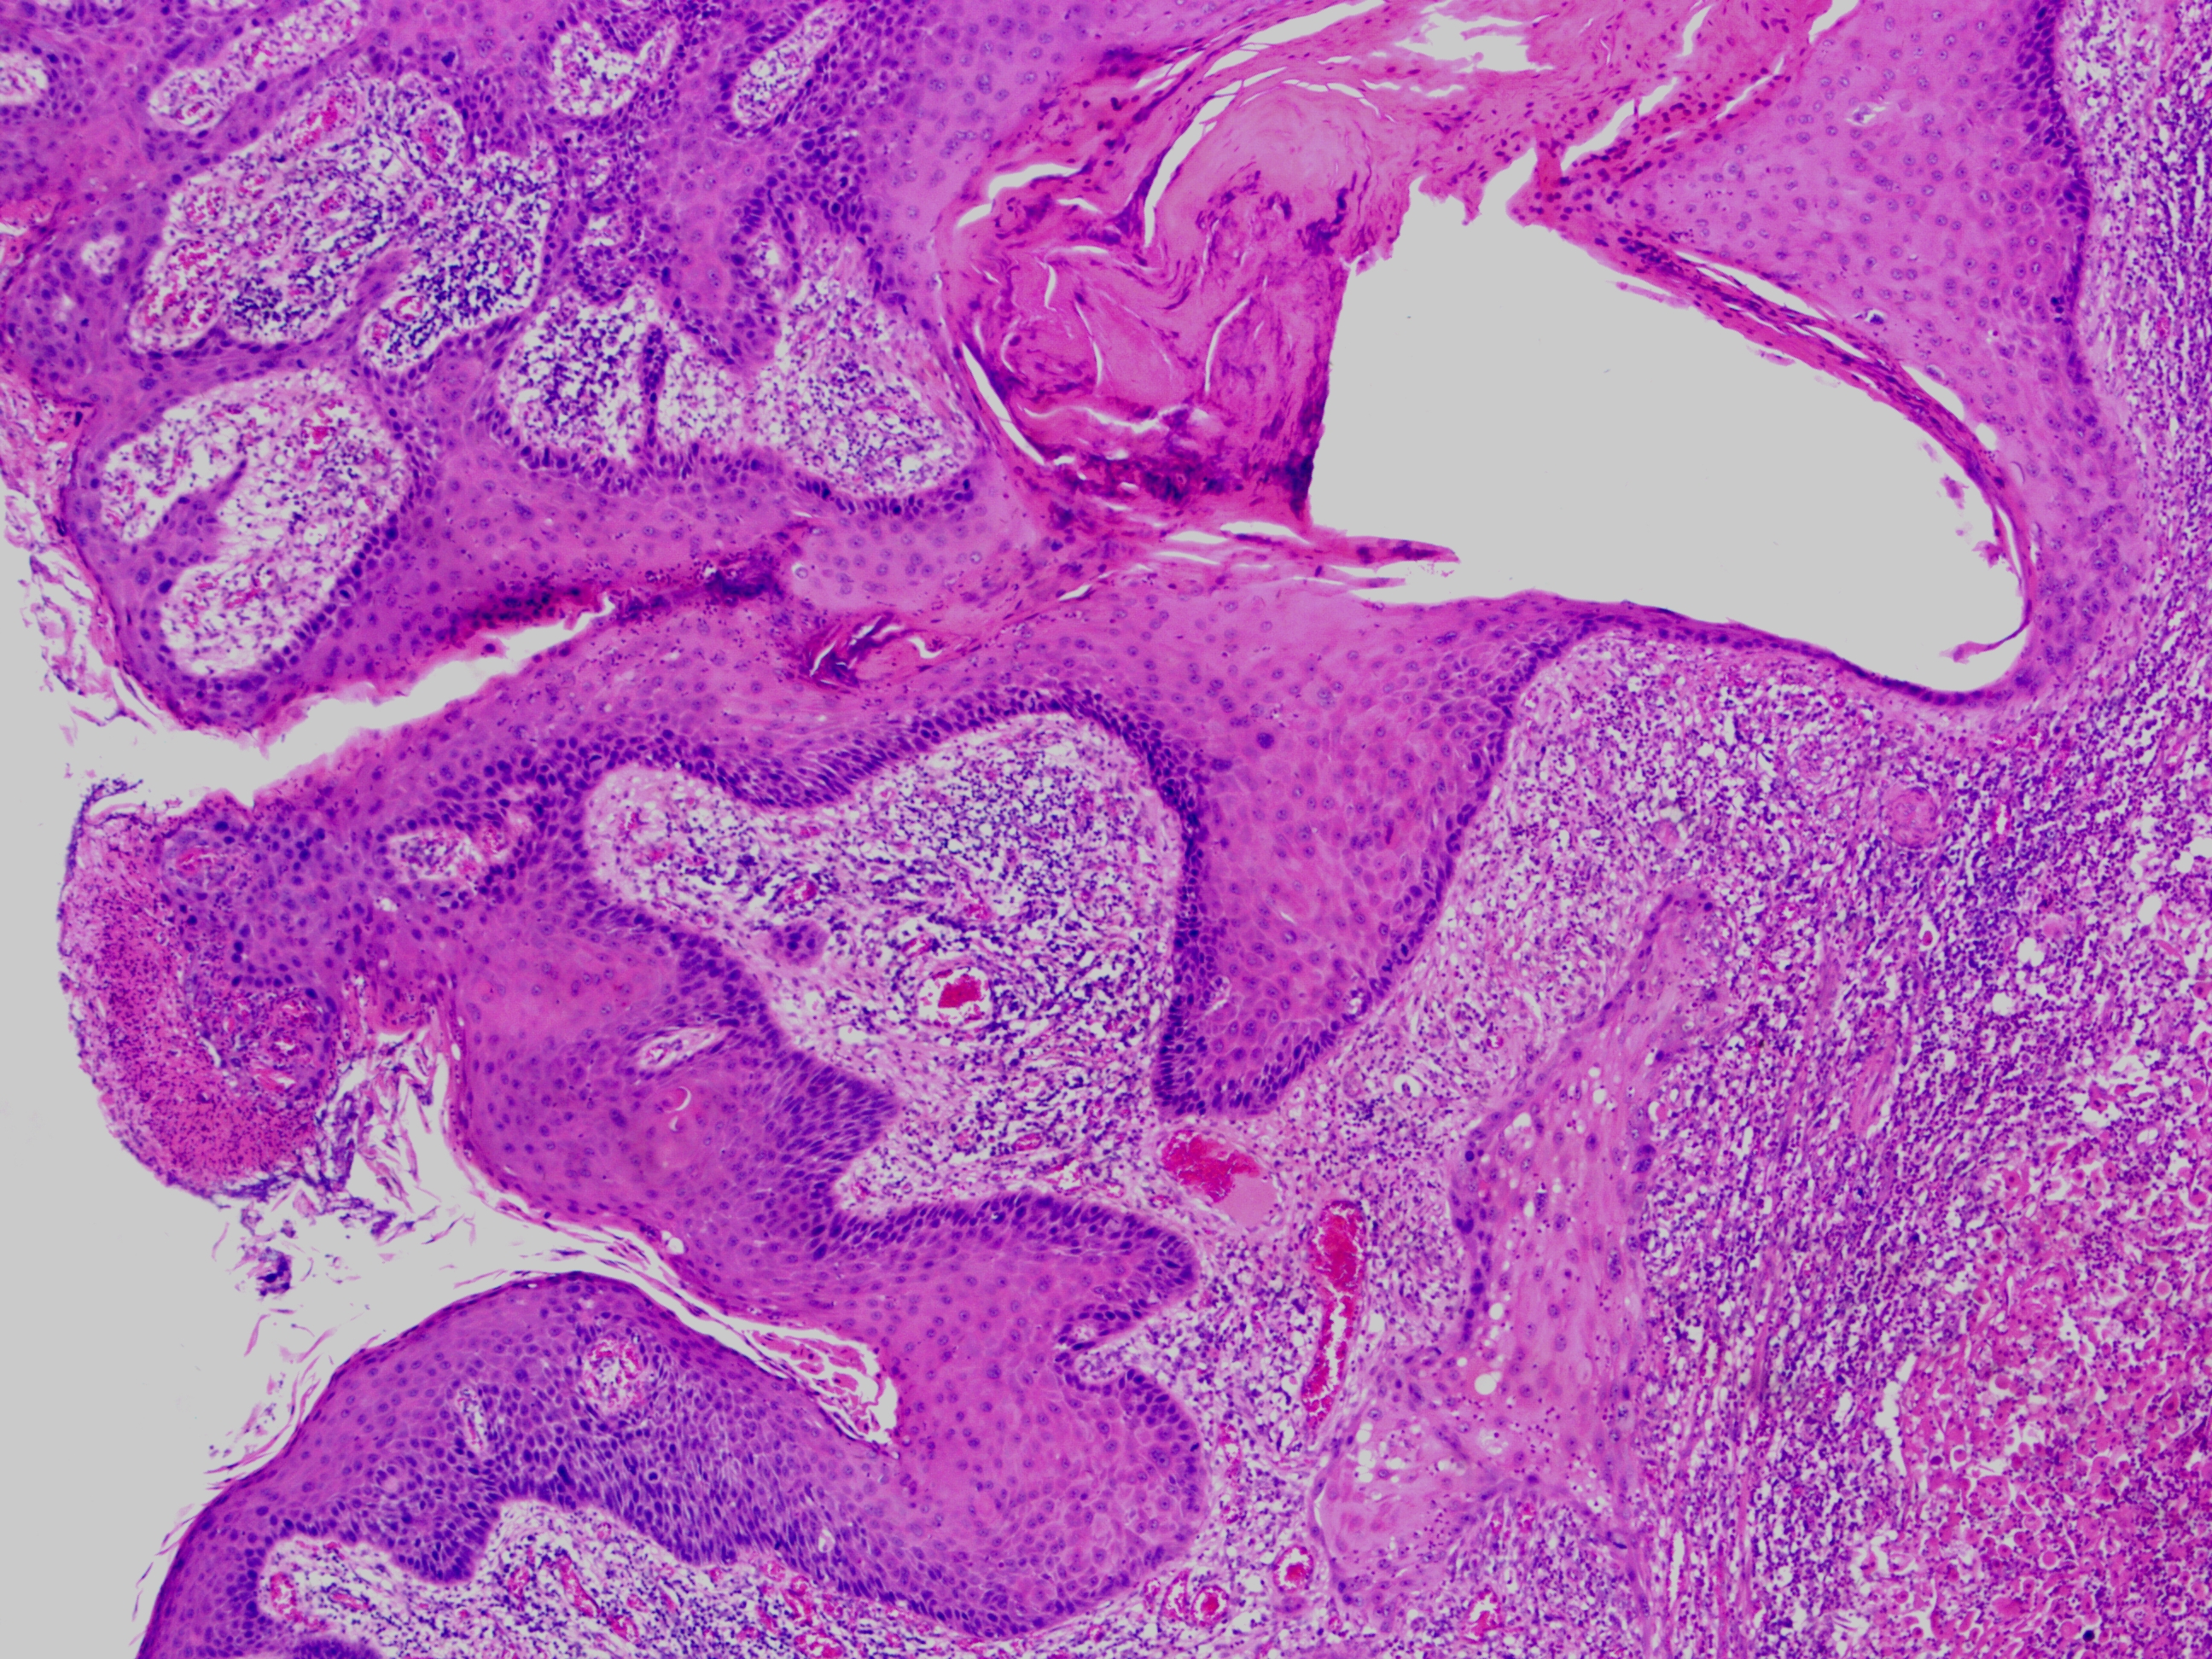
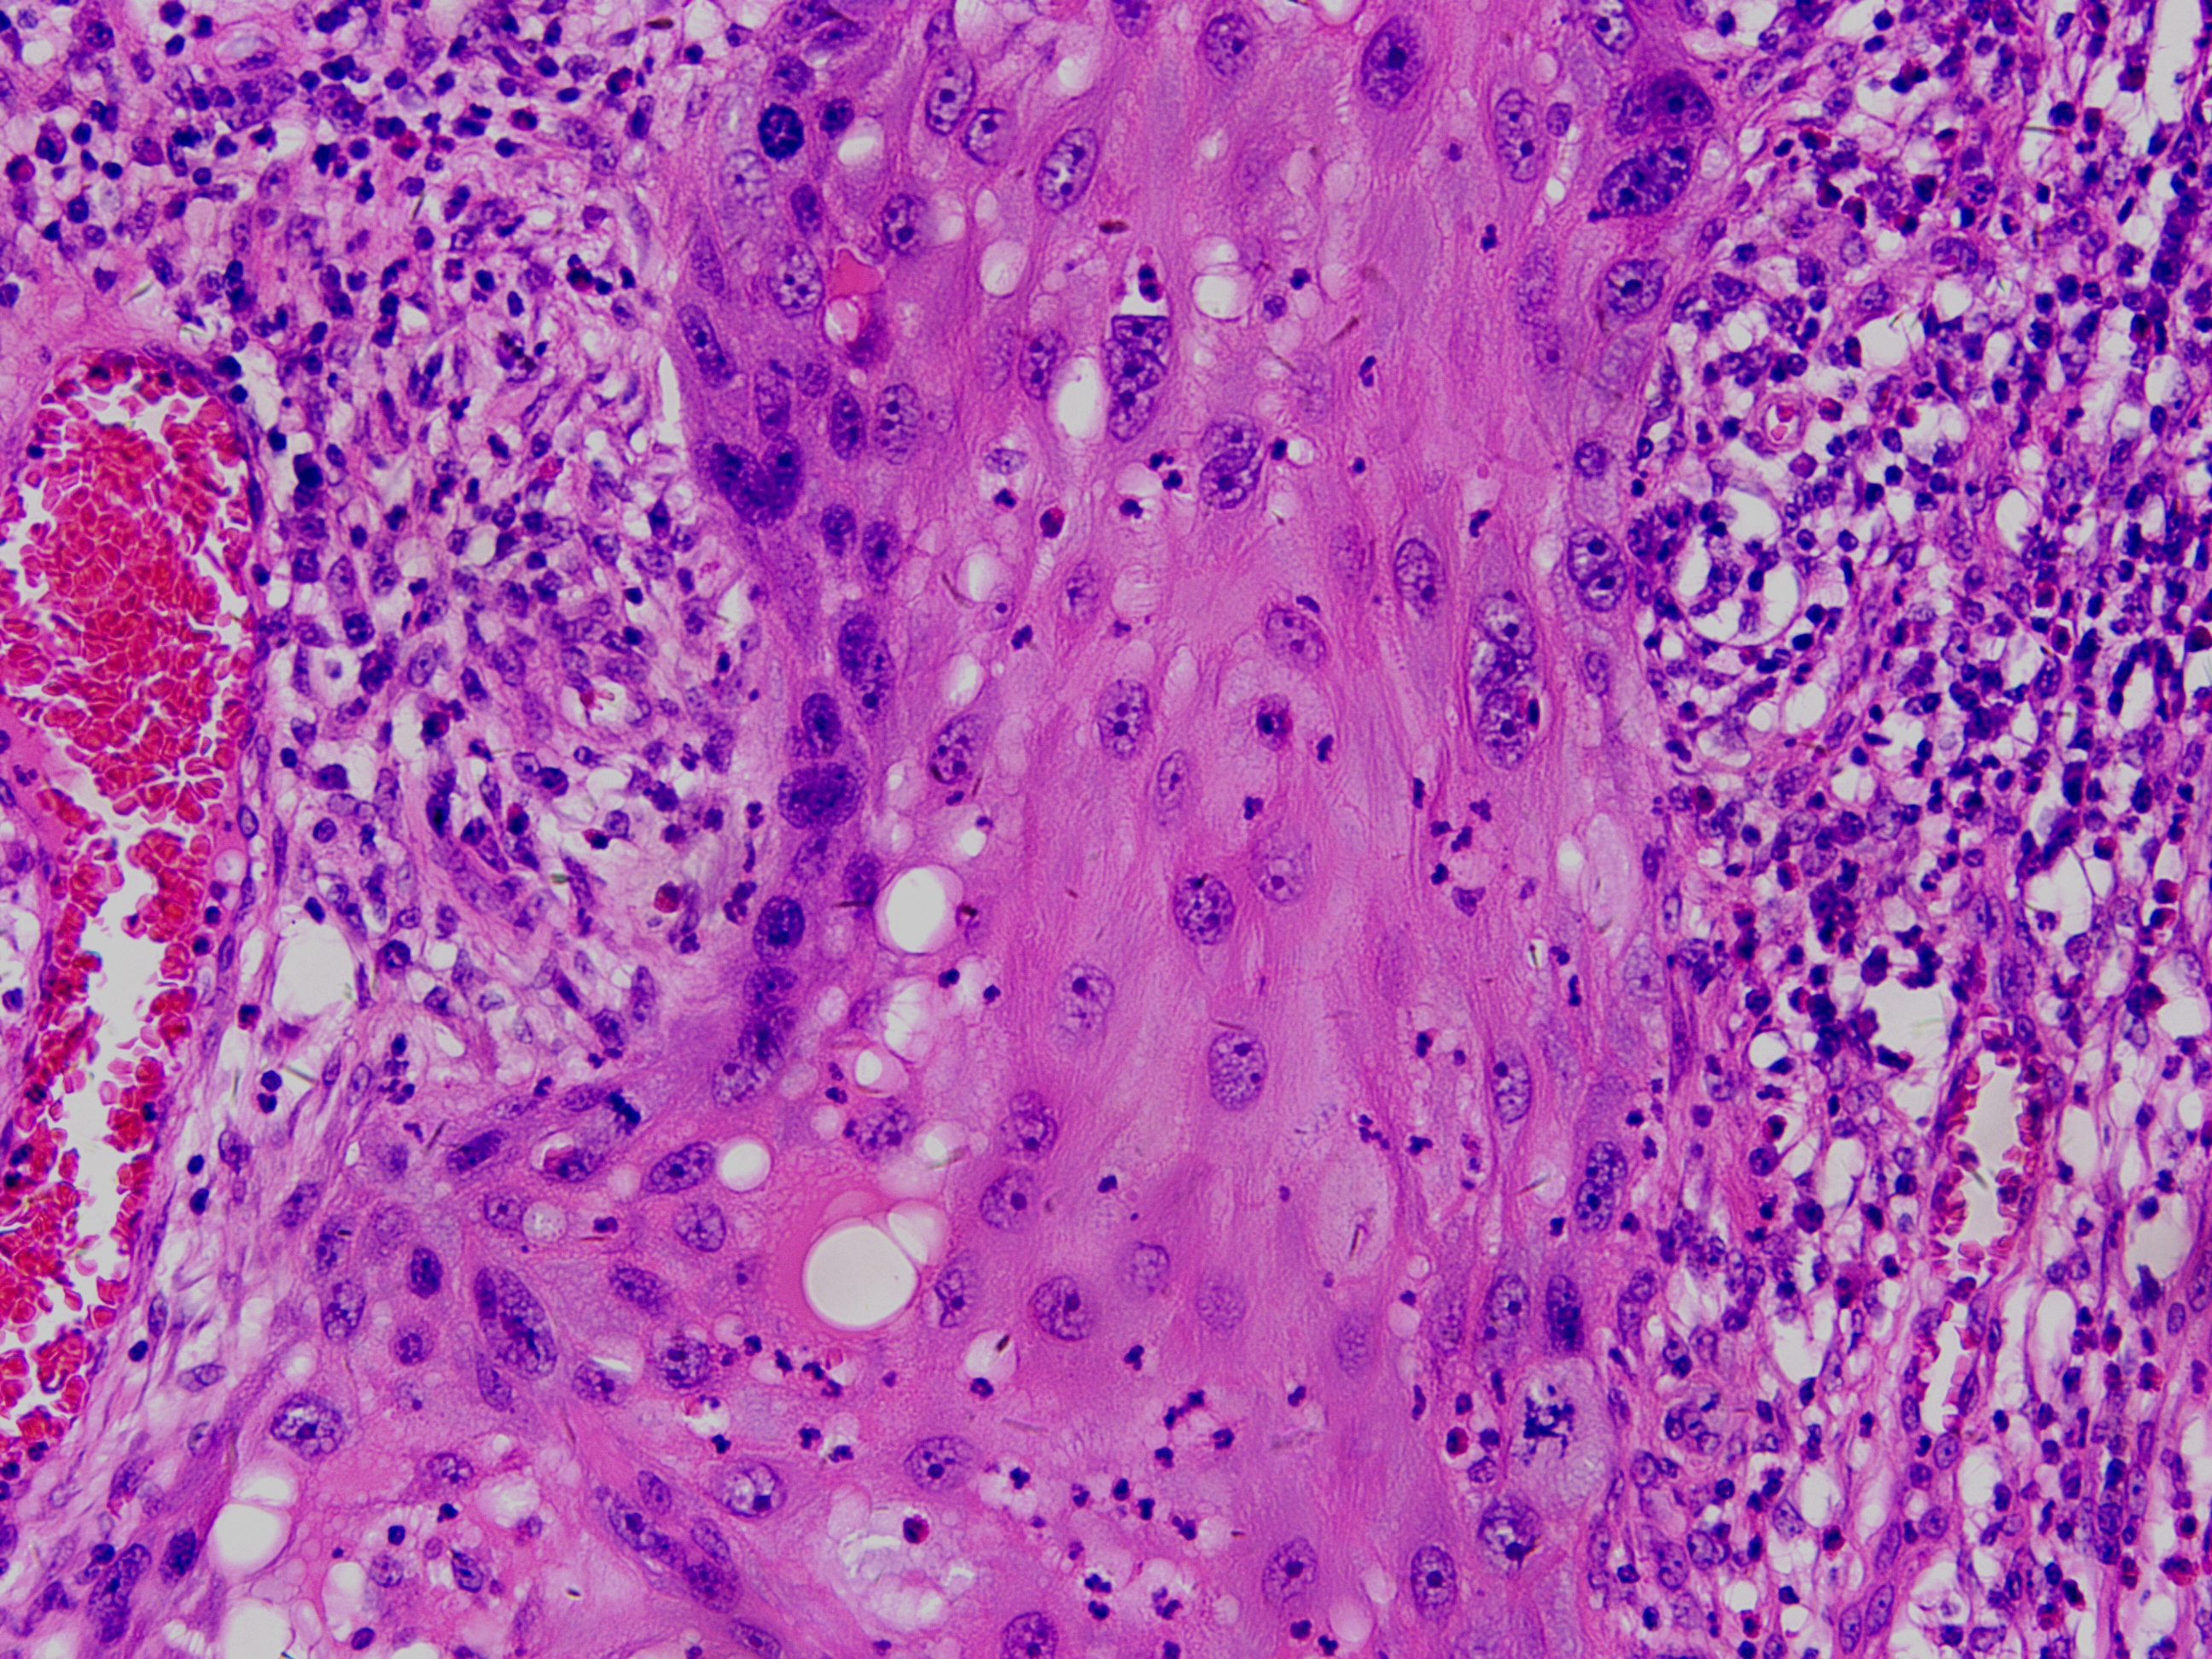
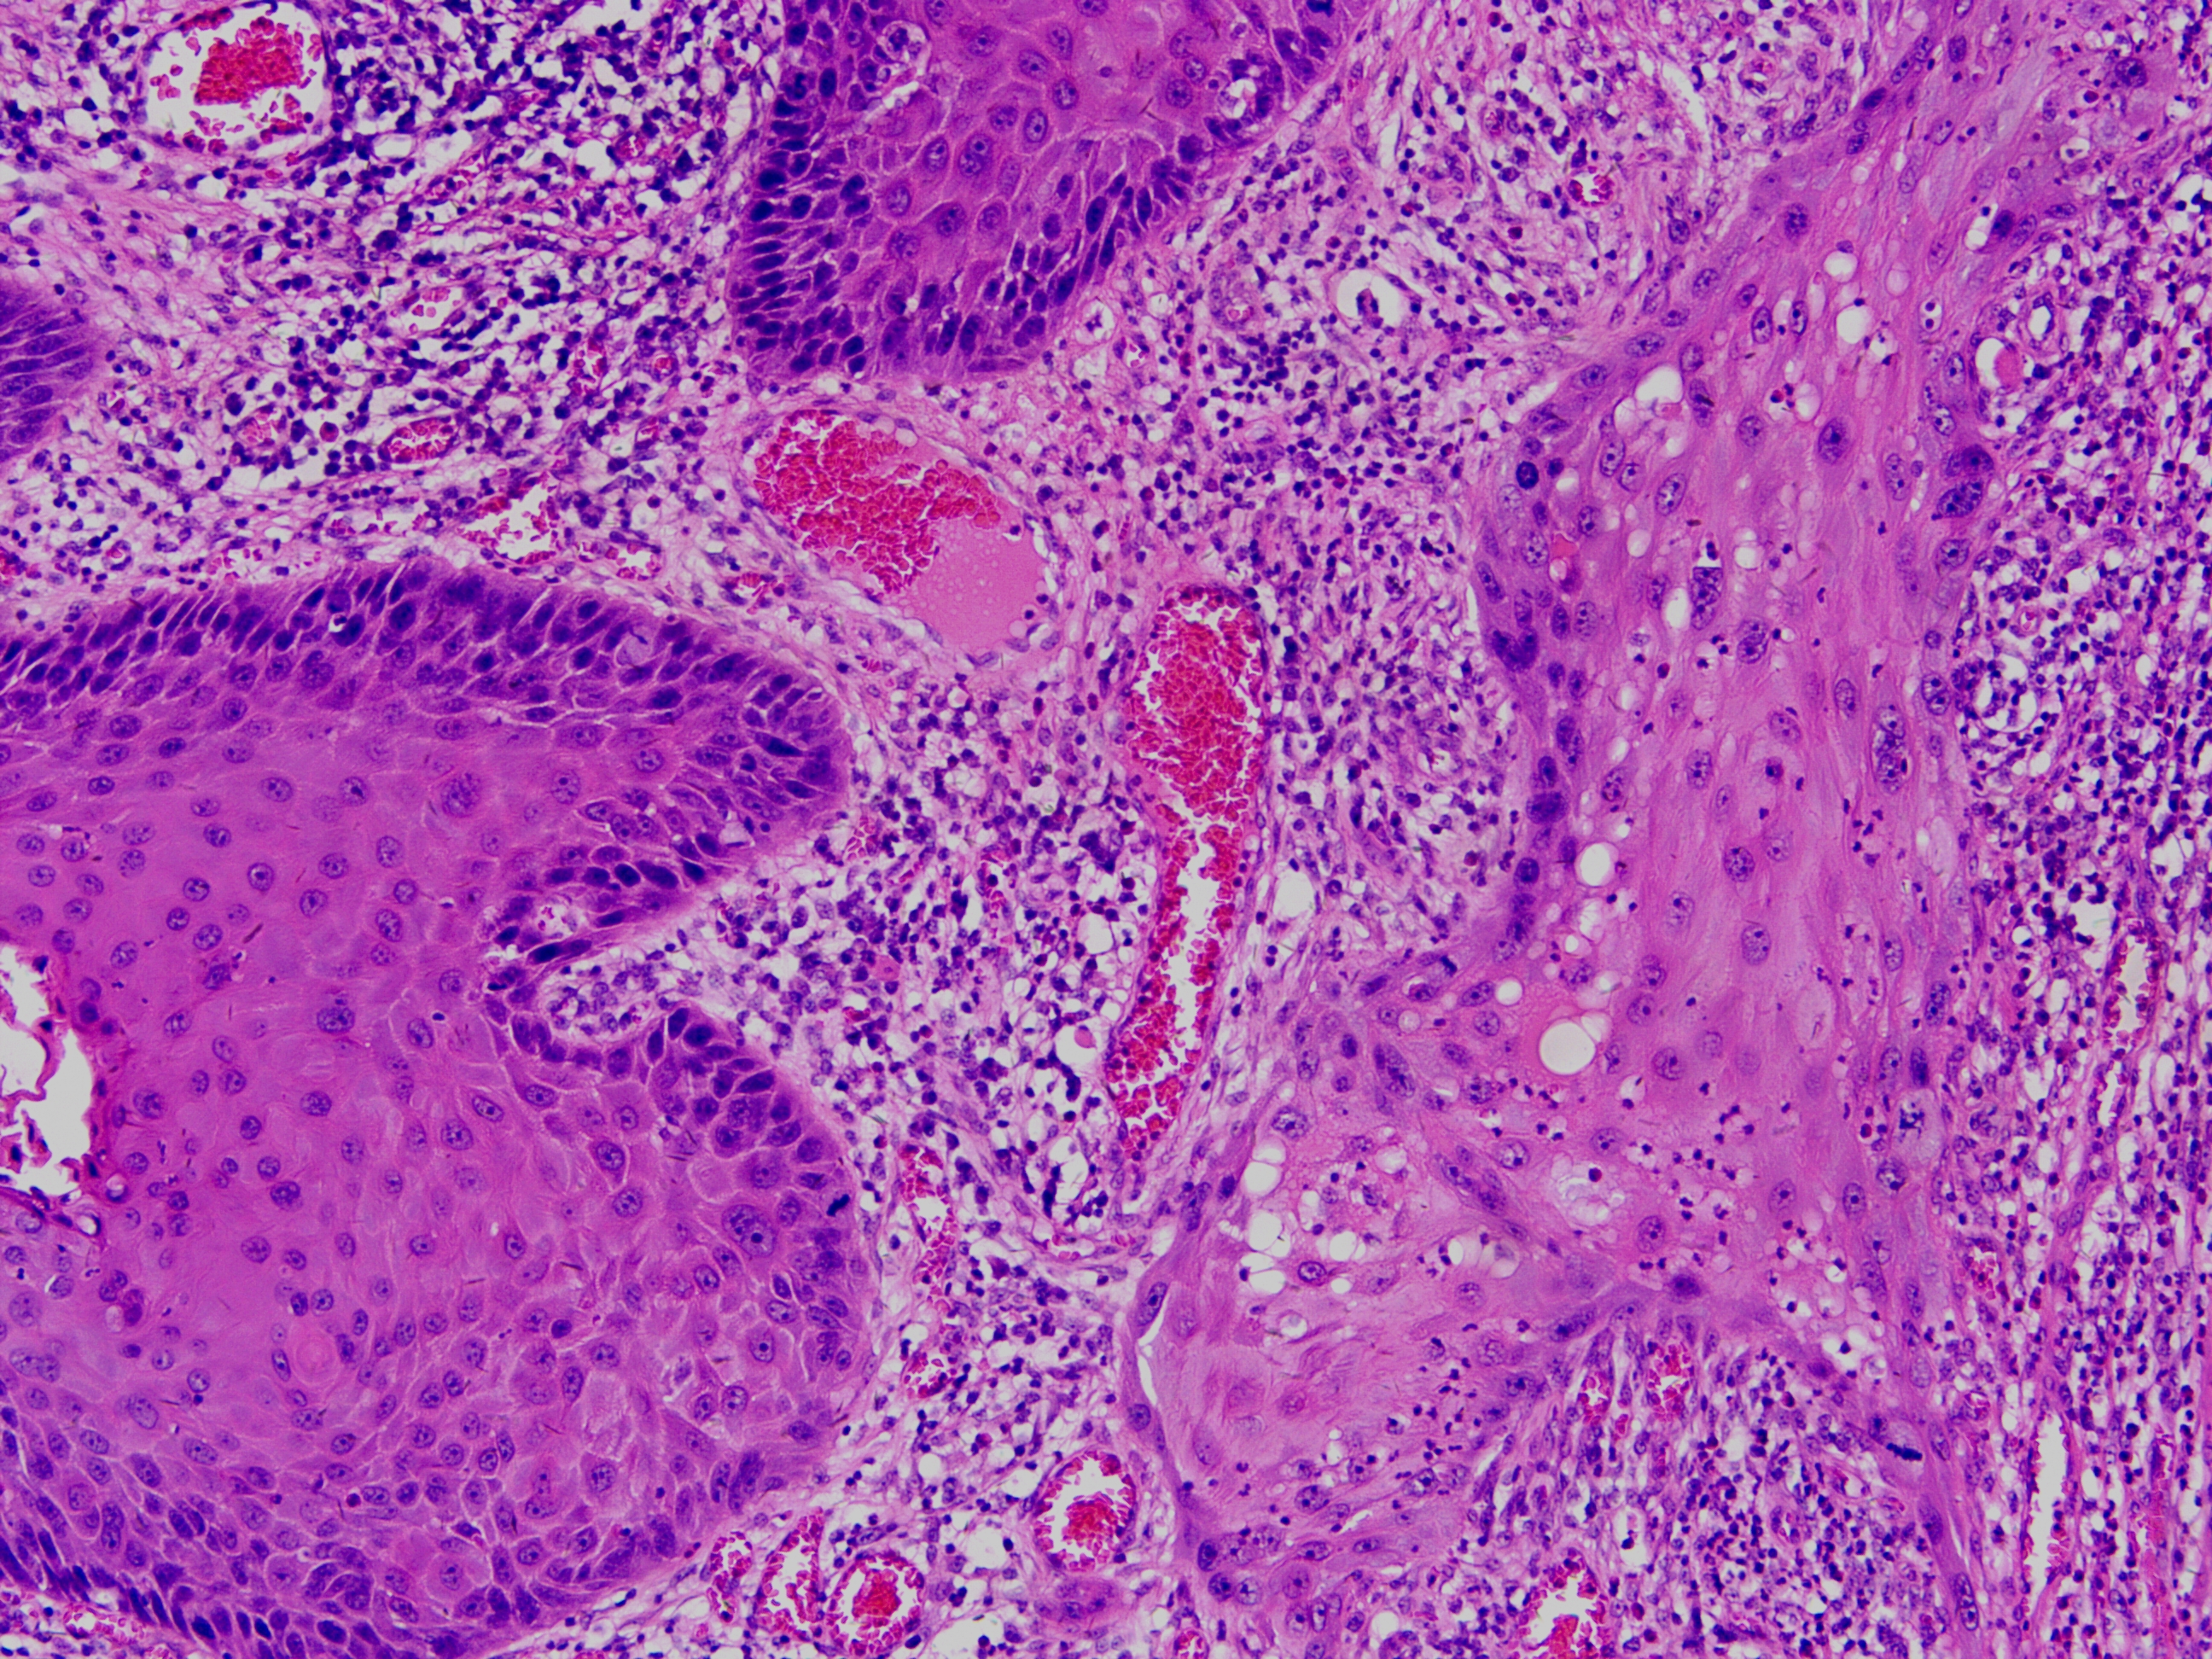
Hematoxylin and eosin section from the gingiva or jaw, with the lesion photographed through the microscope at total magnifications of 40×, 200× and 100×, in that order.
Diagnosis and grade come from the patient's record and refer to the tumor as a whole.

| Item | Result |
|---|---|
| Diagnosis | squamous cell carcinoma |
| Differentiation | well differentiated |